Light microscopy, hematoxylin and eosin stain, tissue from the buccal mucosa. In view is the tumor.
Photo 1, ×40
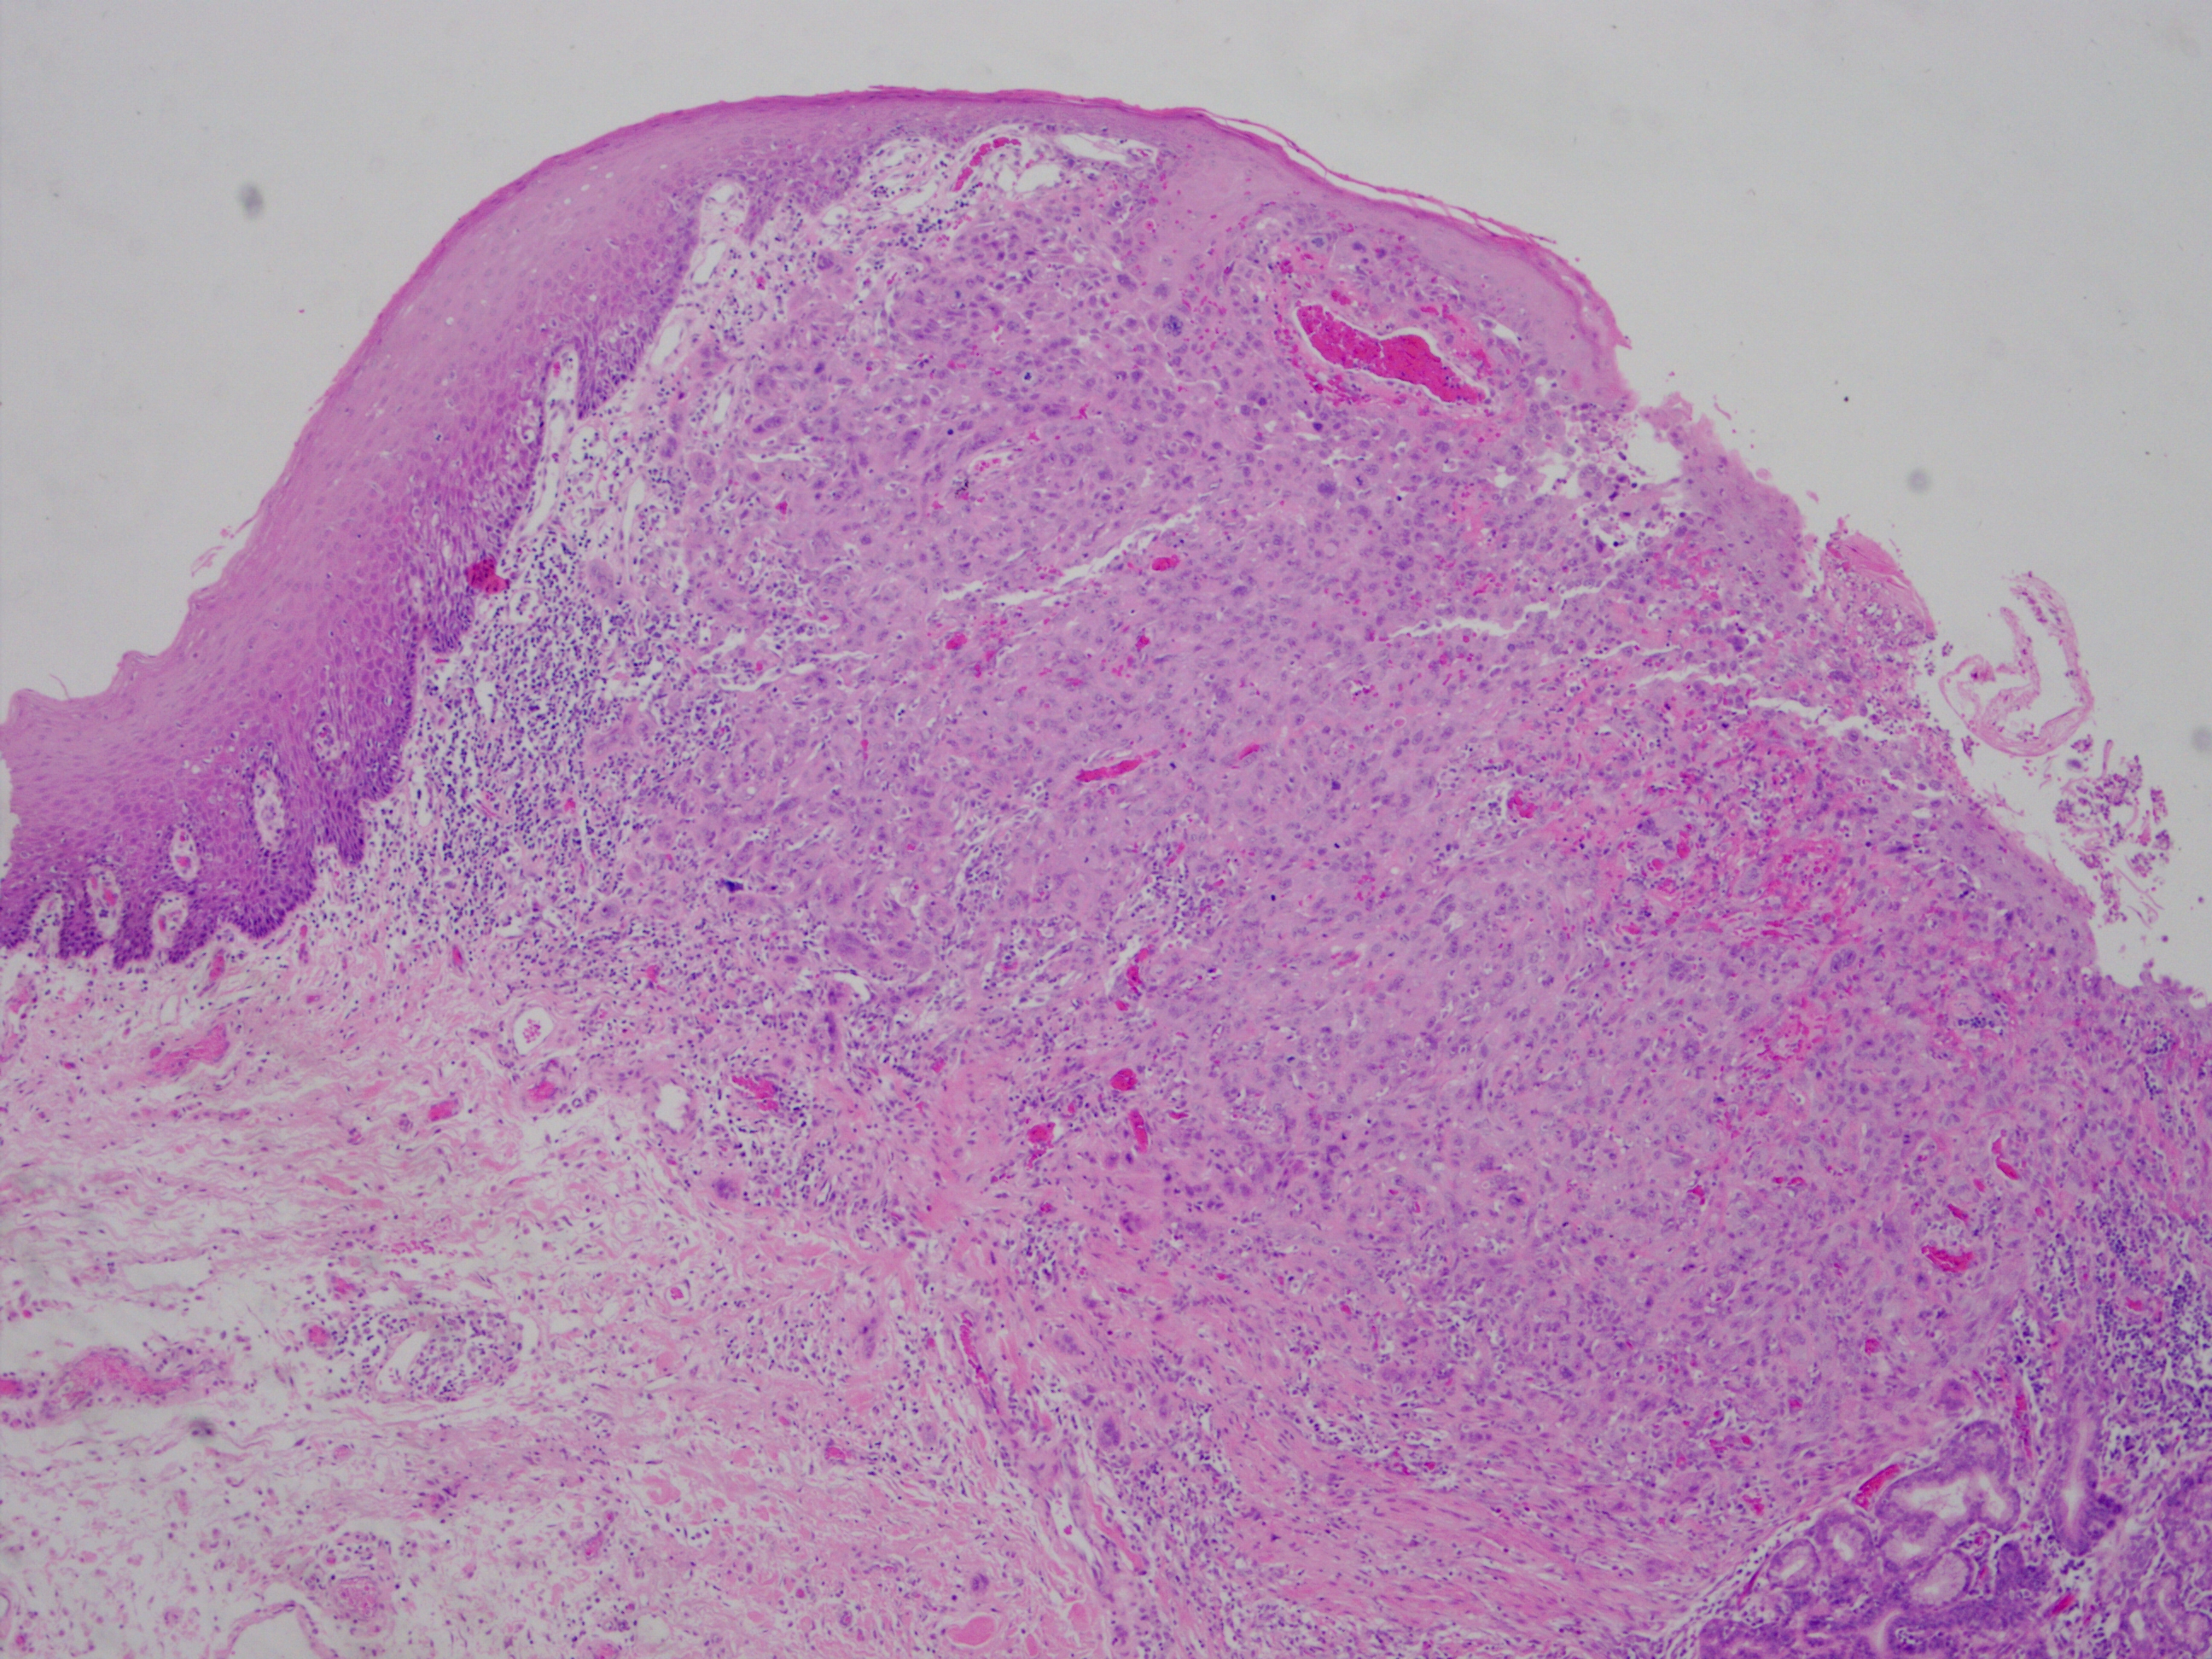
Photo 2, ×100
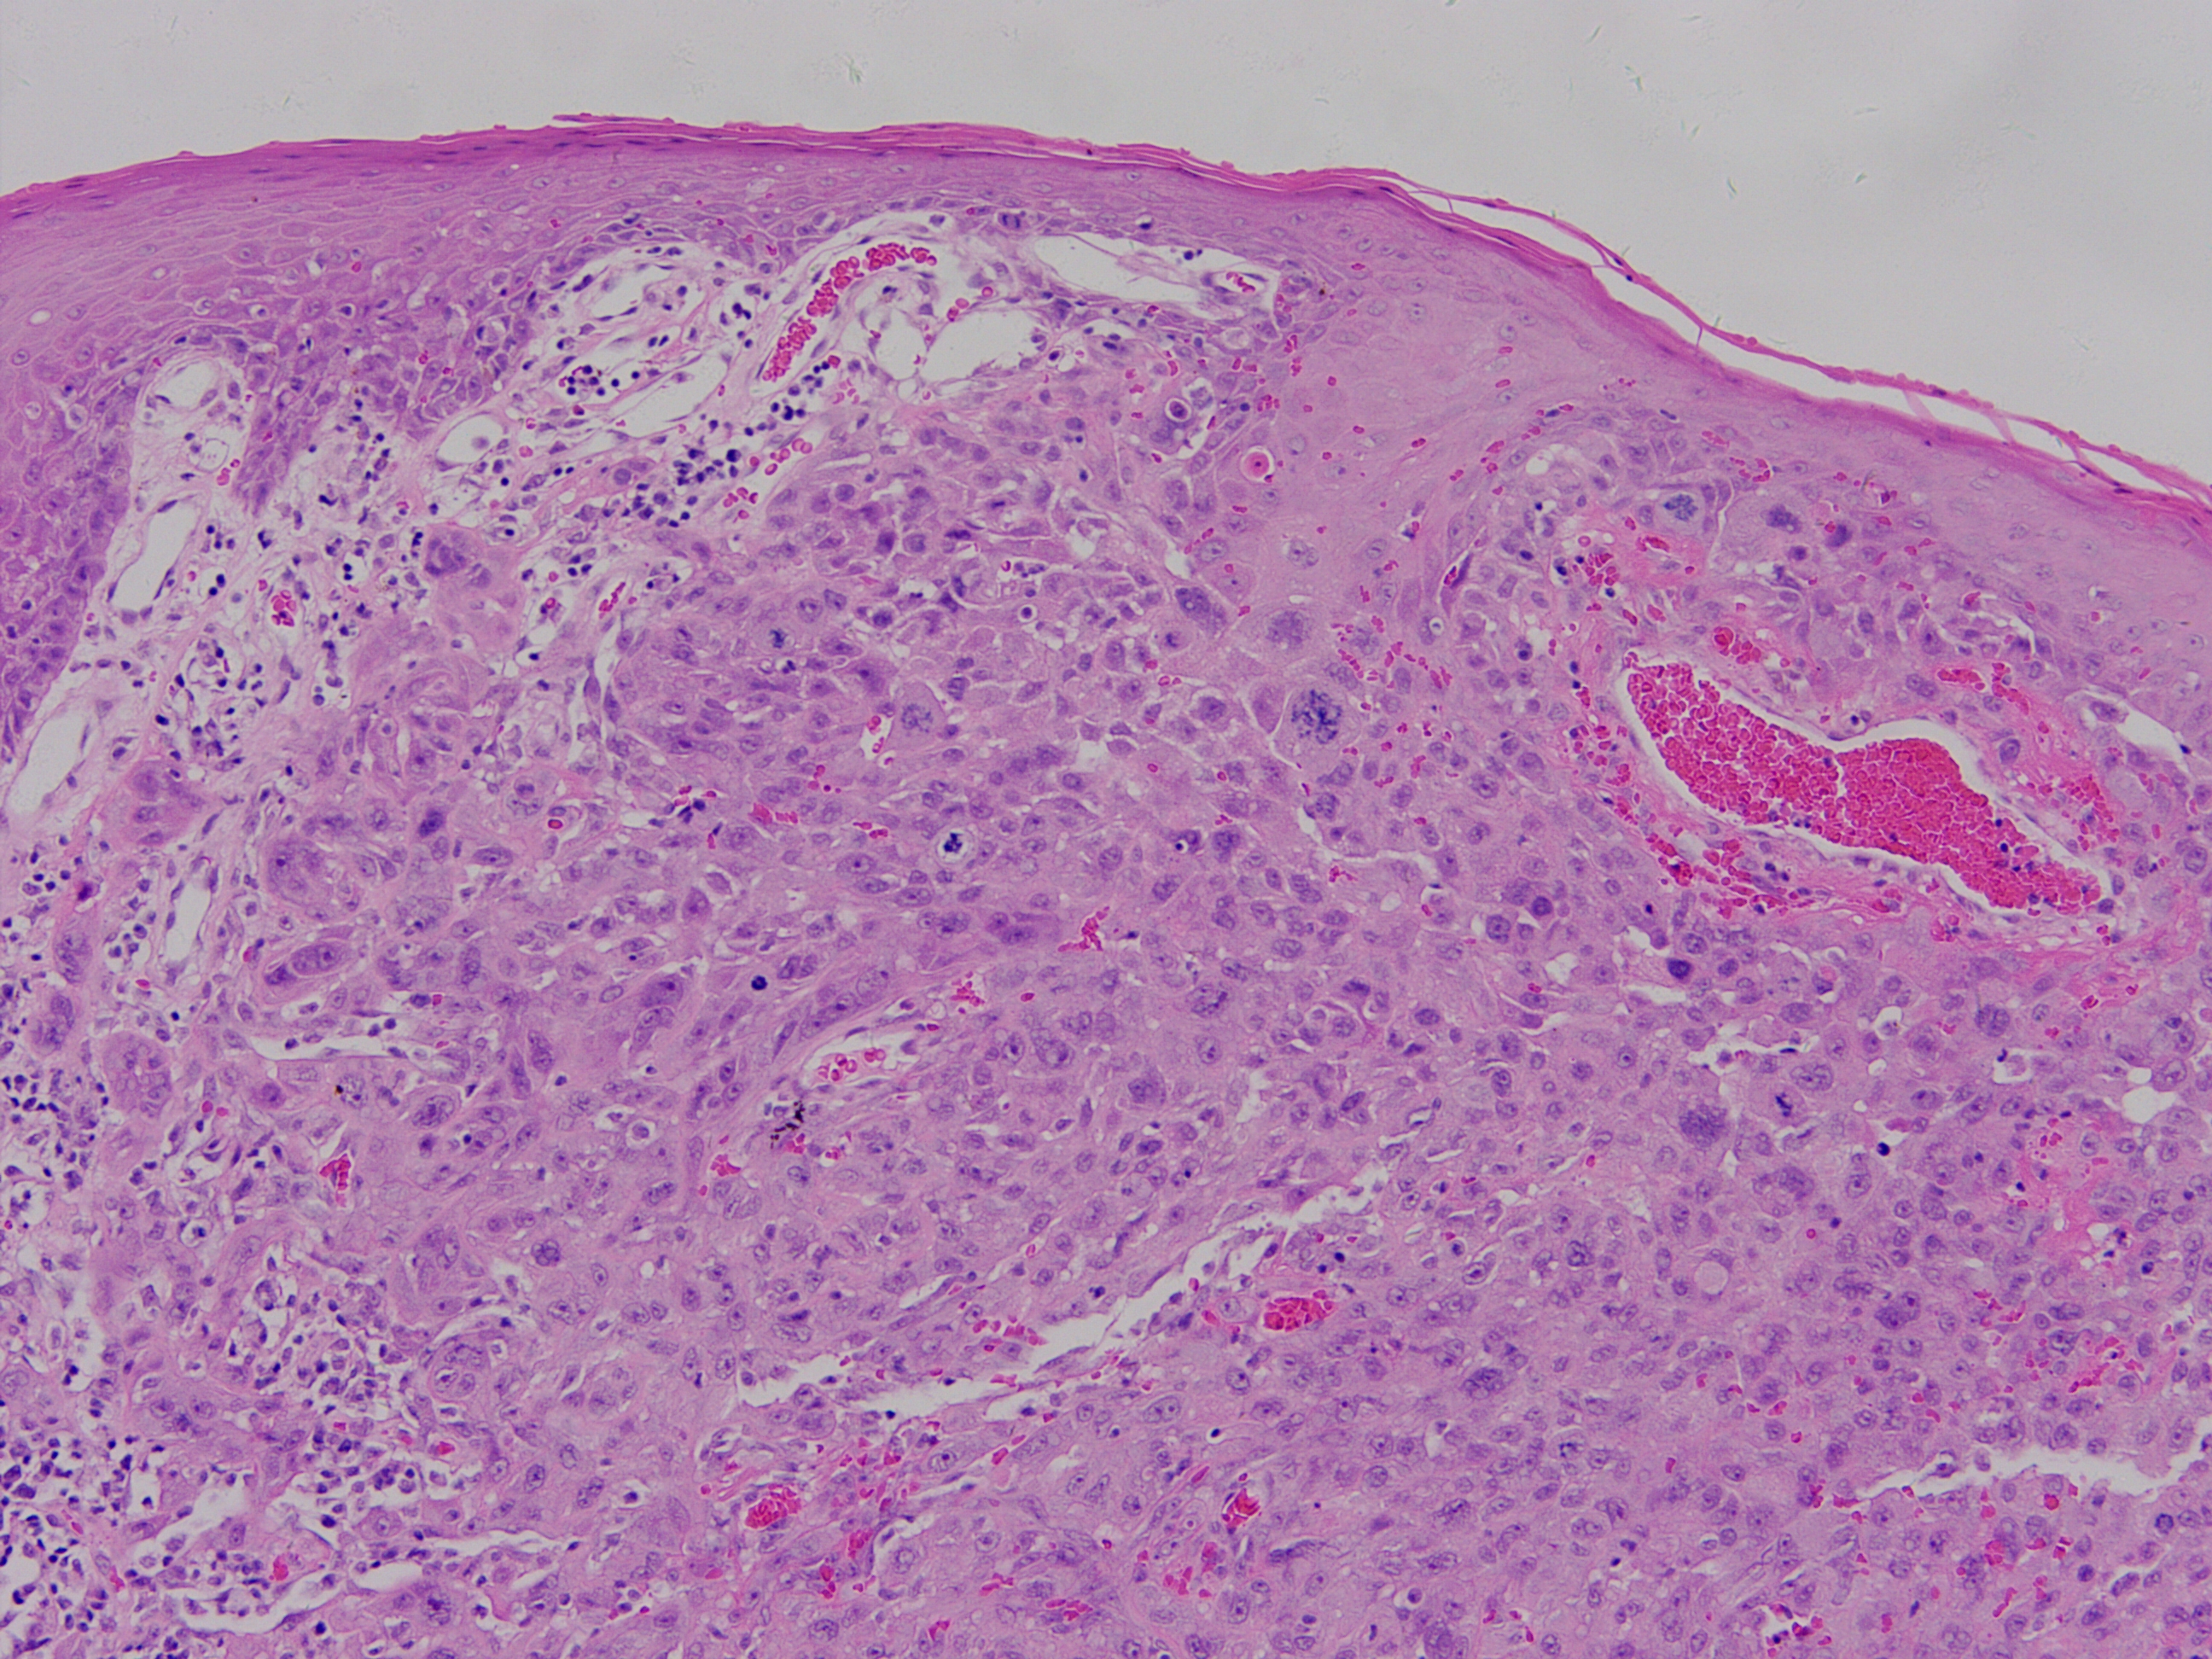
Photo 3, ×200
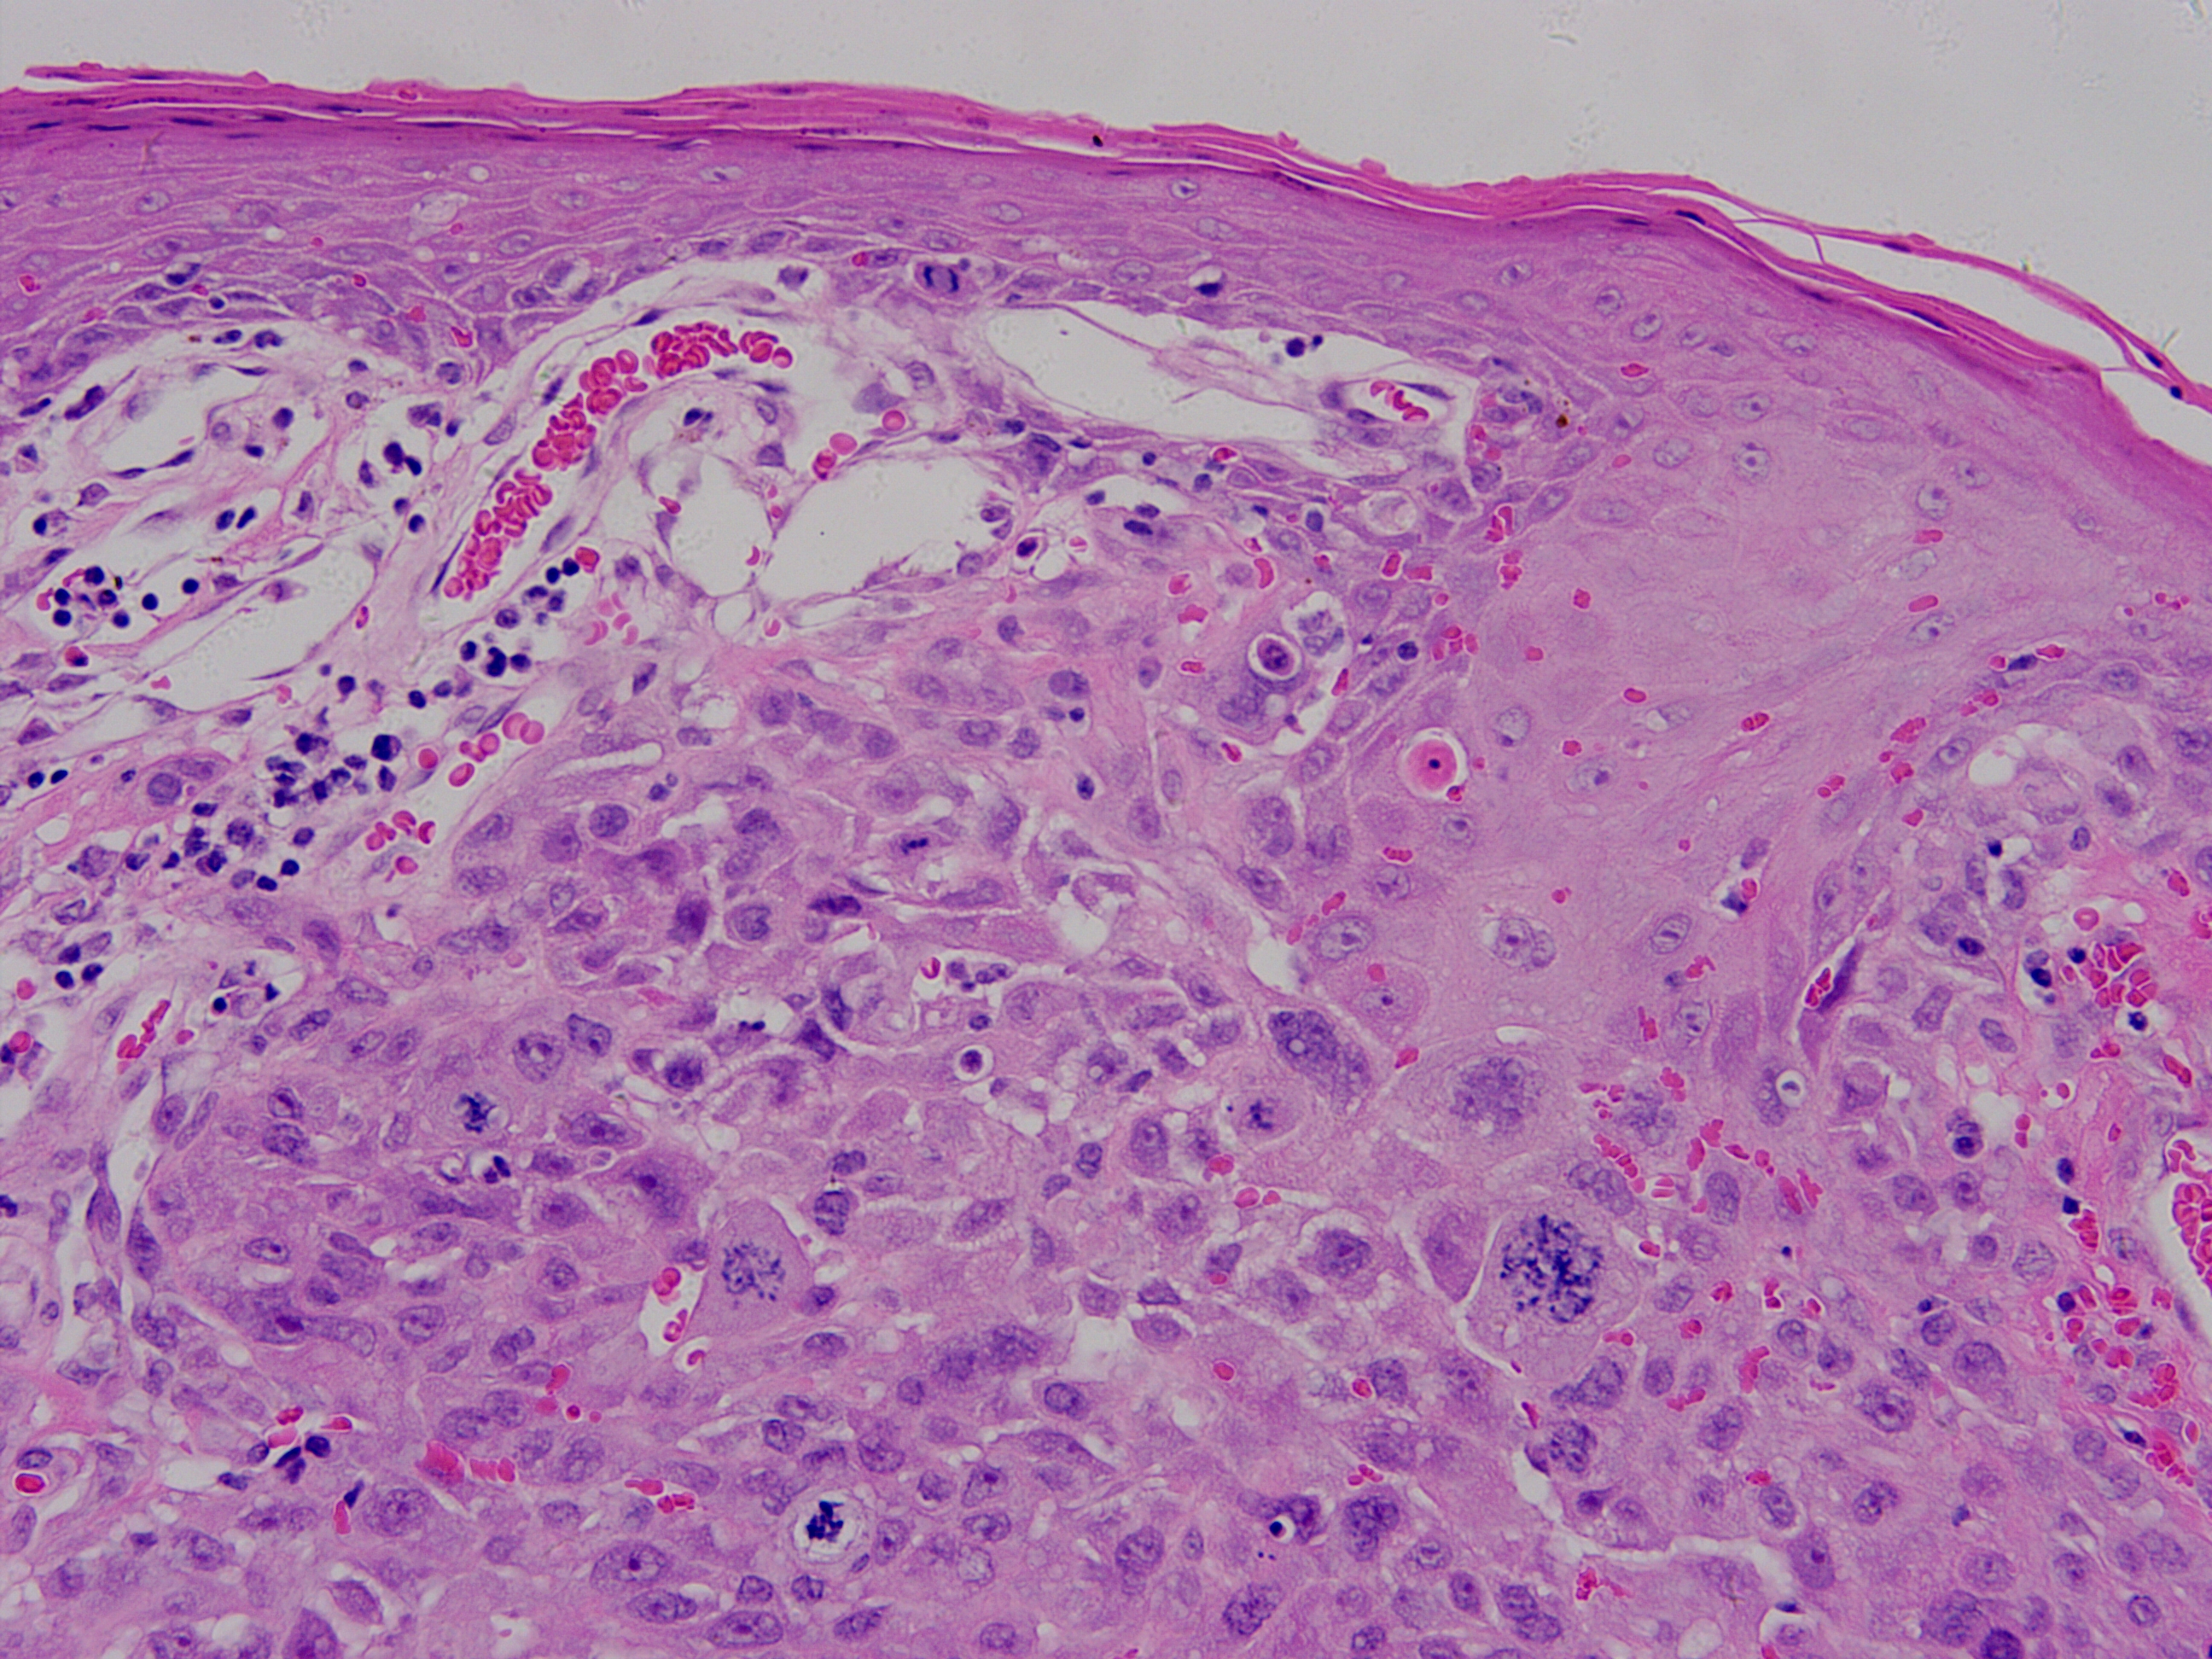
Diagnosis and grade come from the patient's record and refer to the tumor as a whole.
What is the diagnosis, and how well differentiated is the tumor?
Squamous cell carcinoma, moderately differentiated.